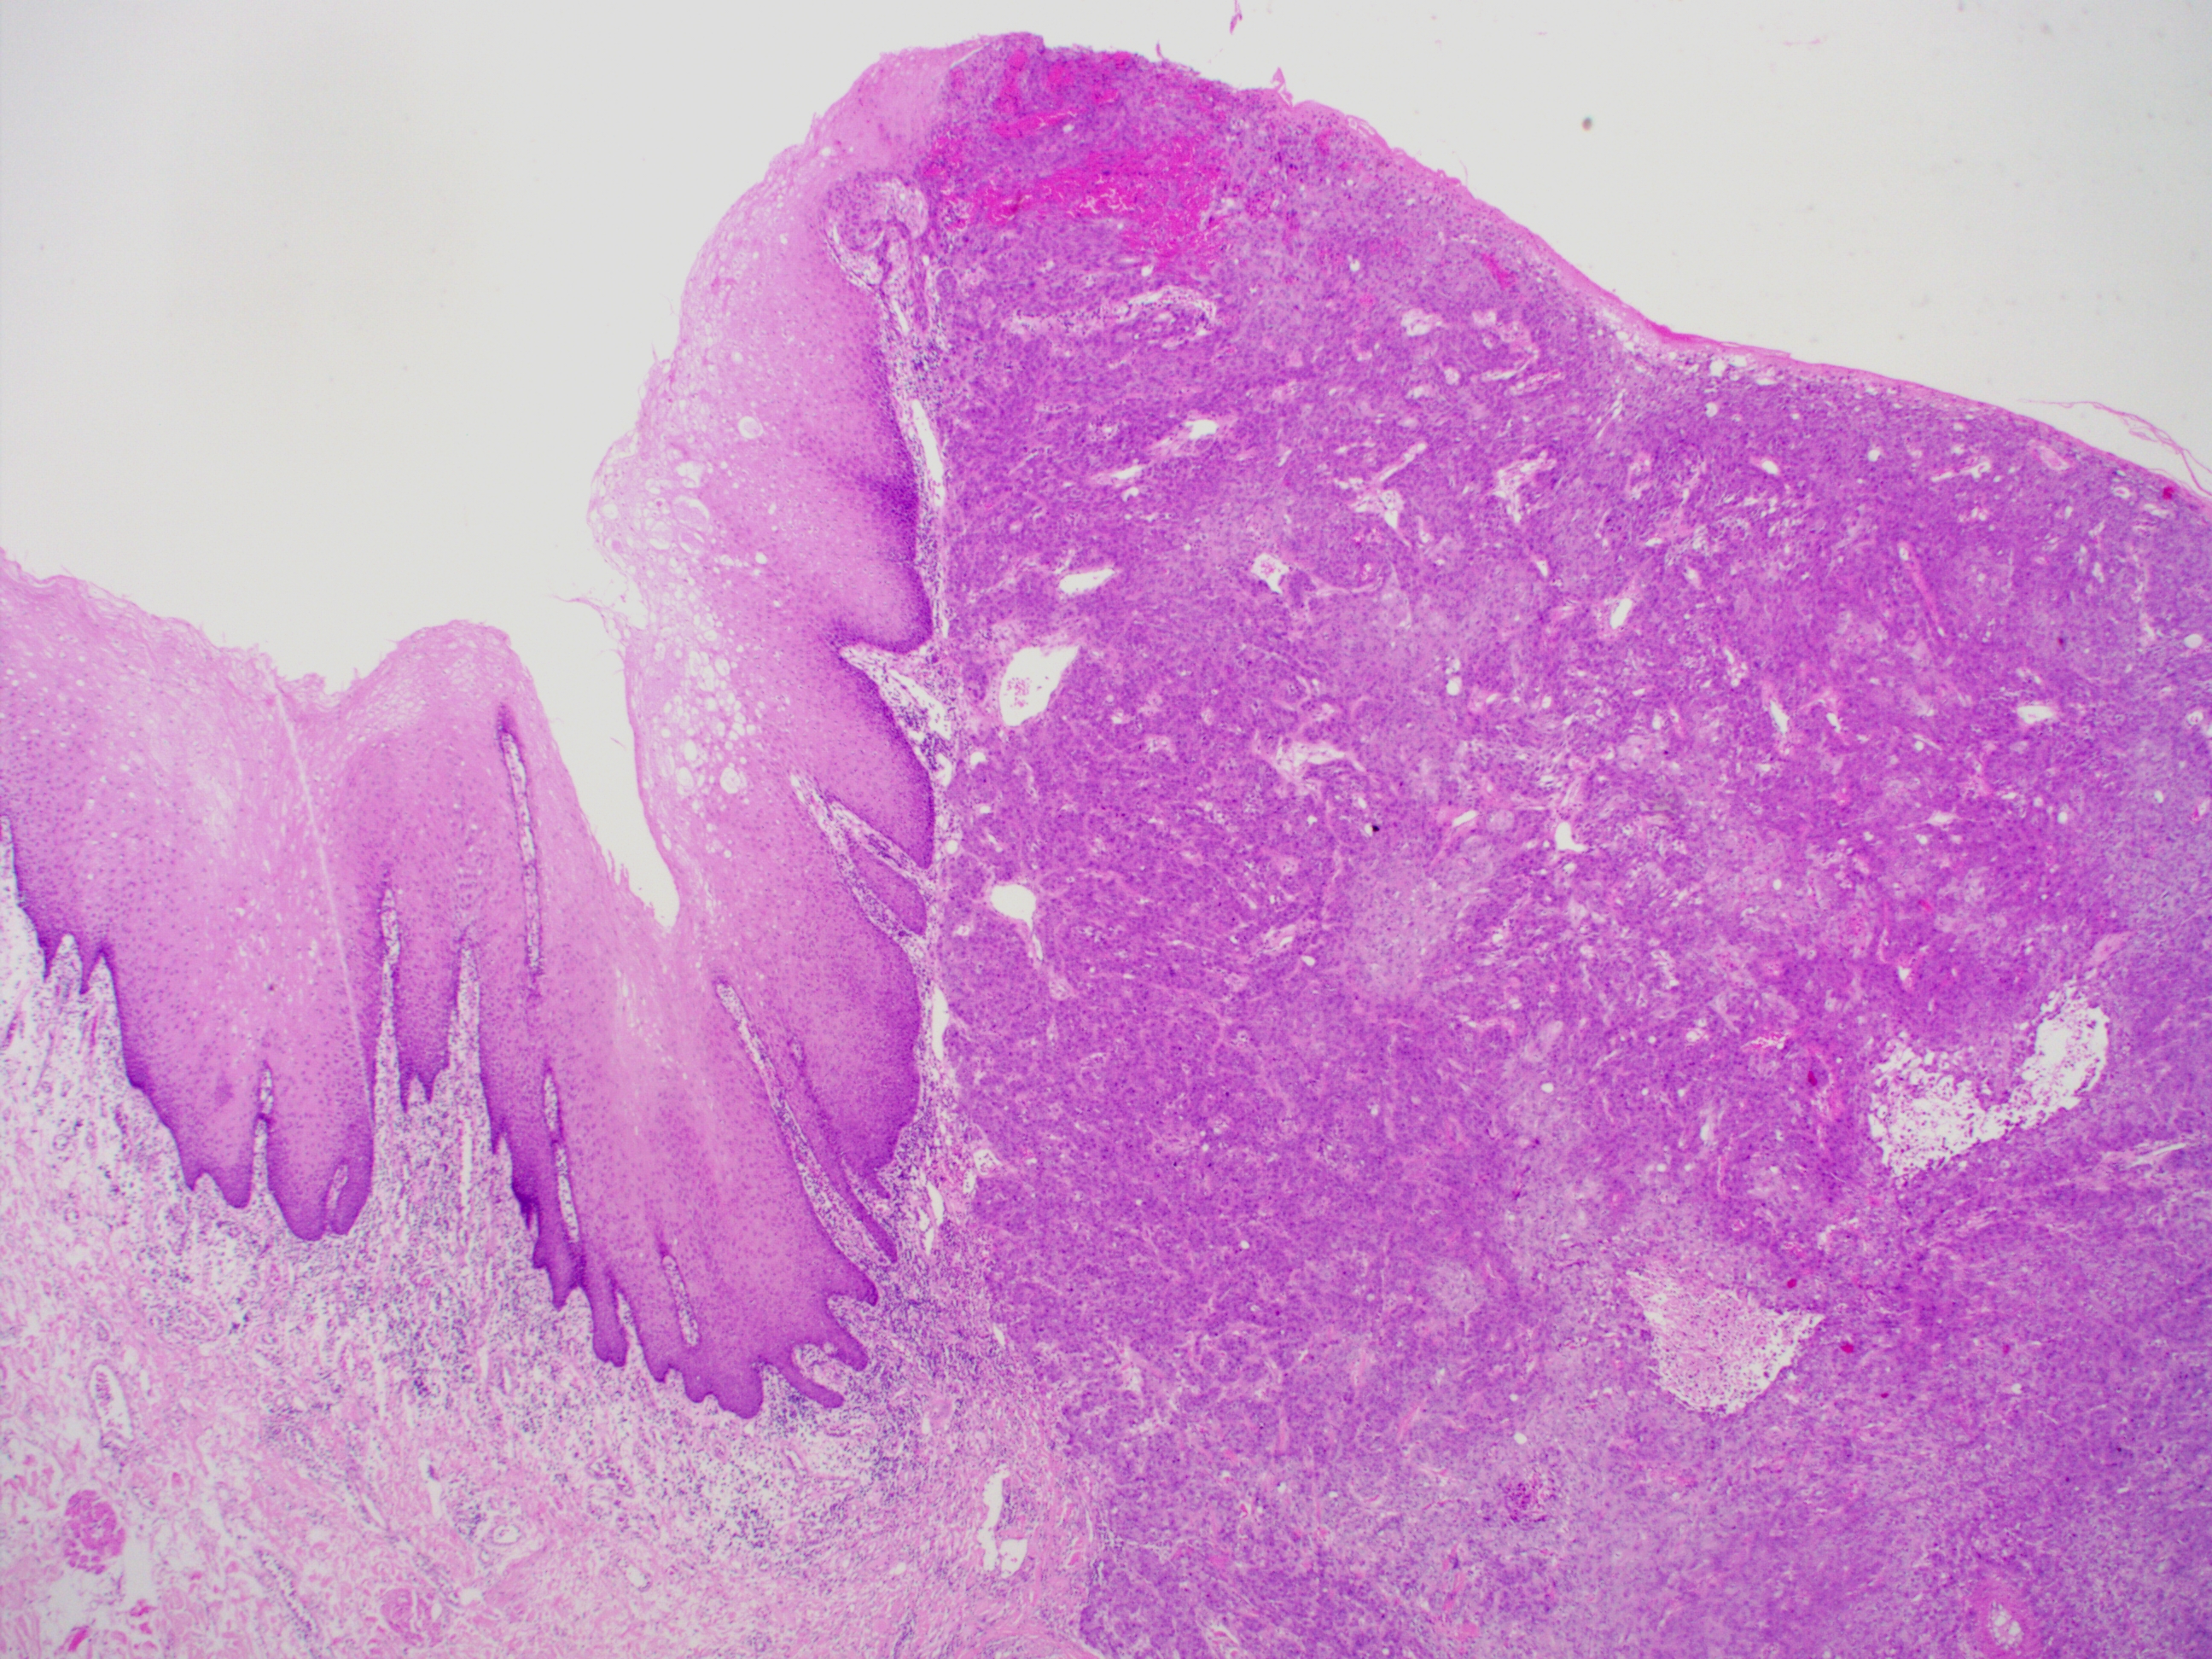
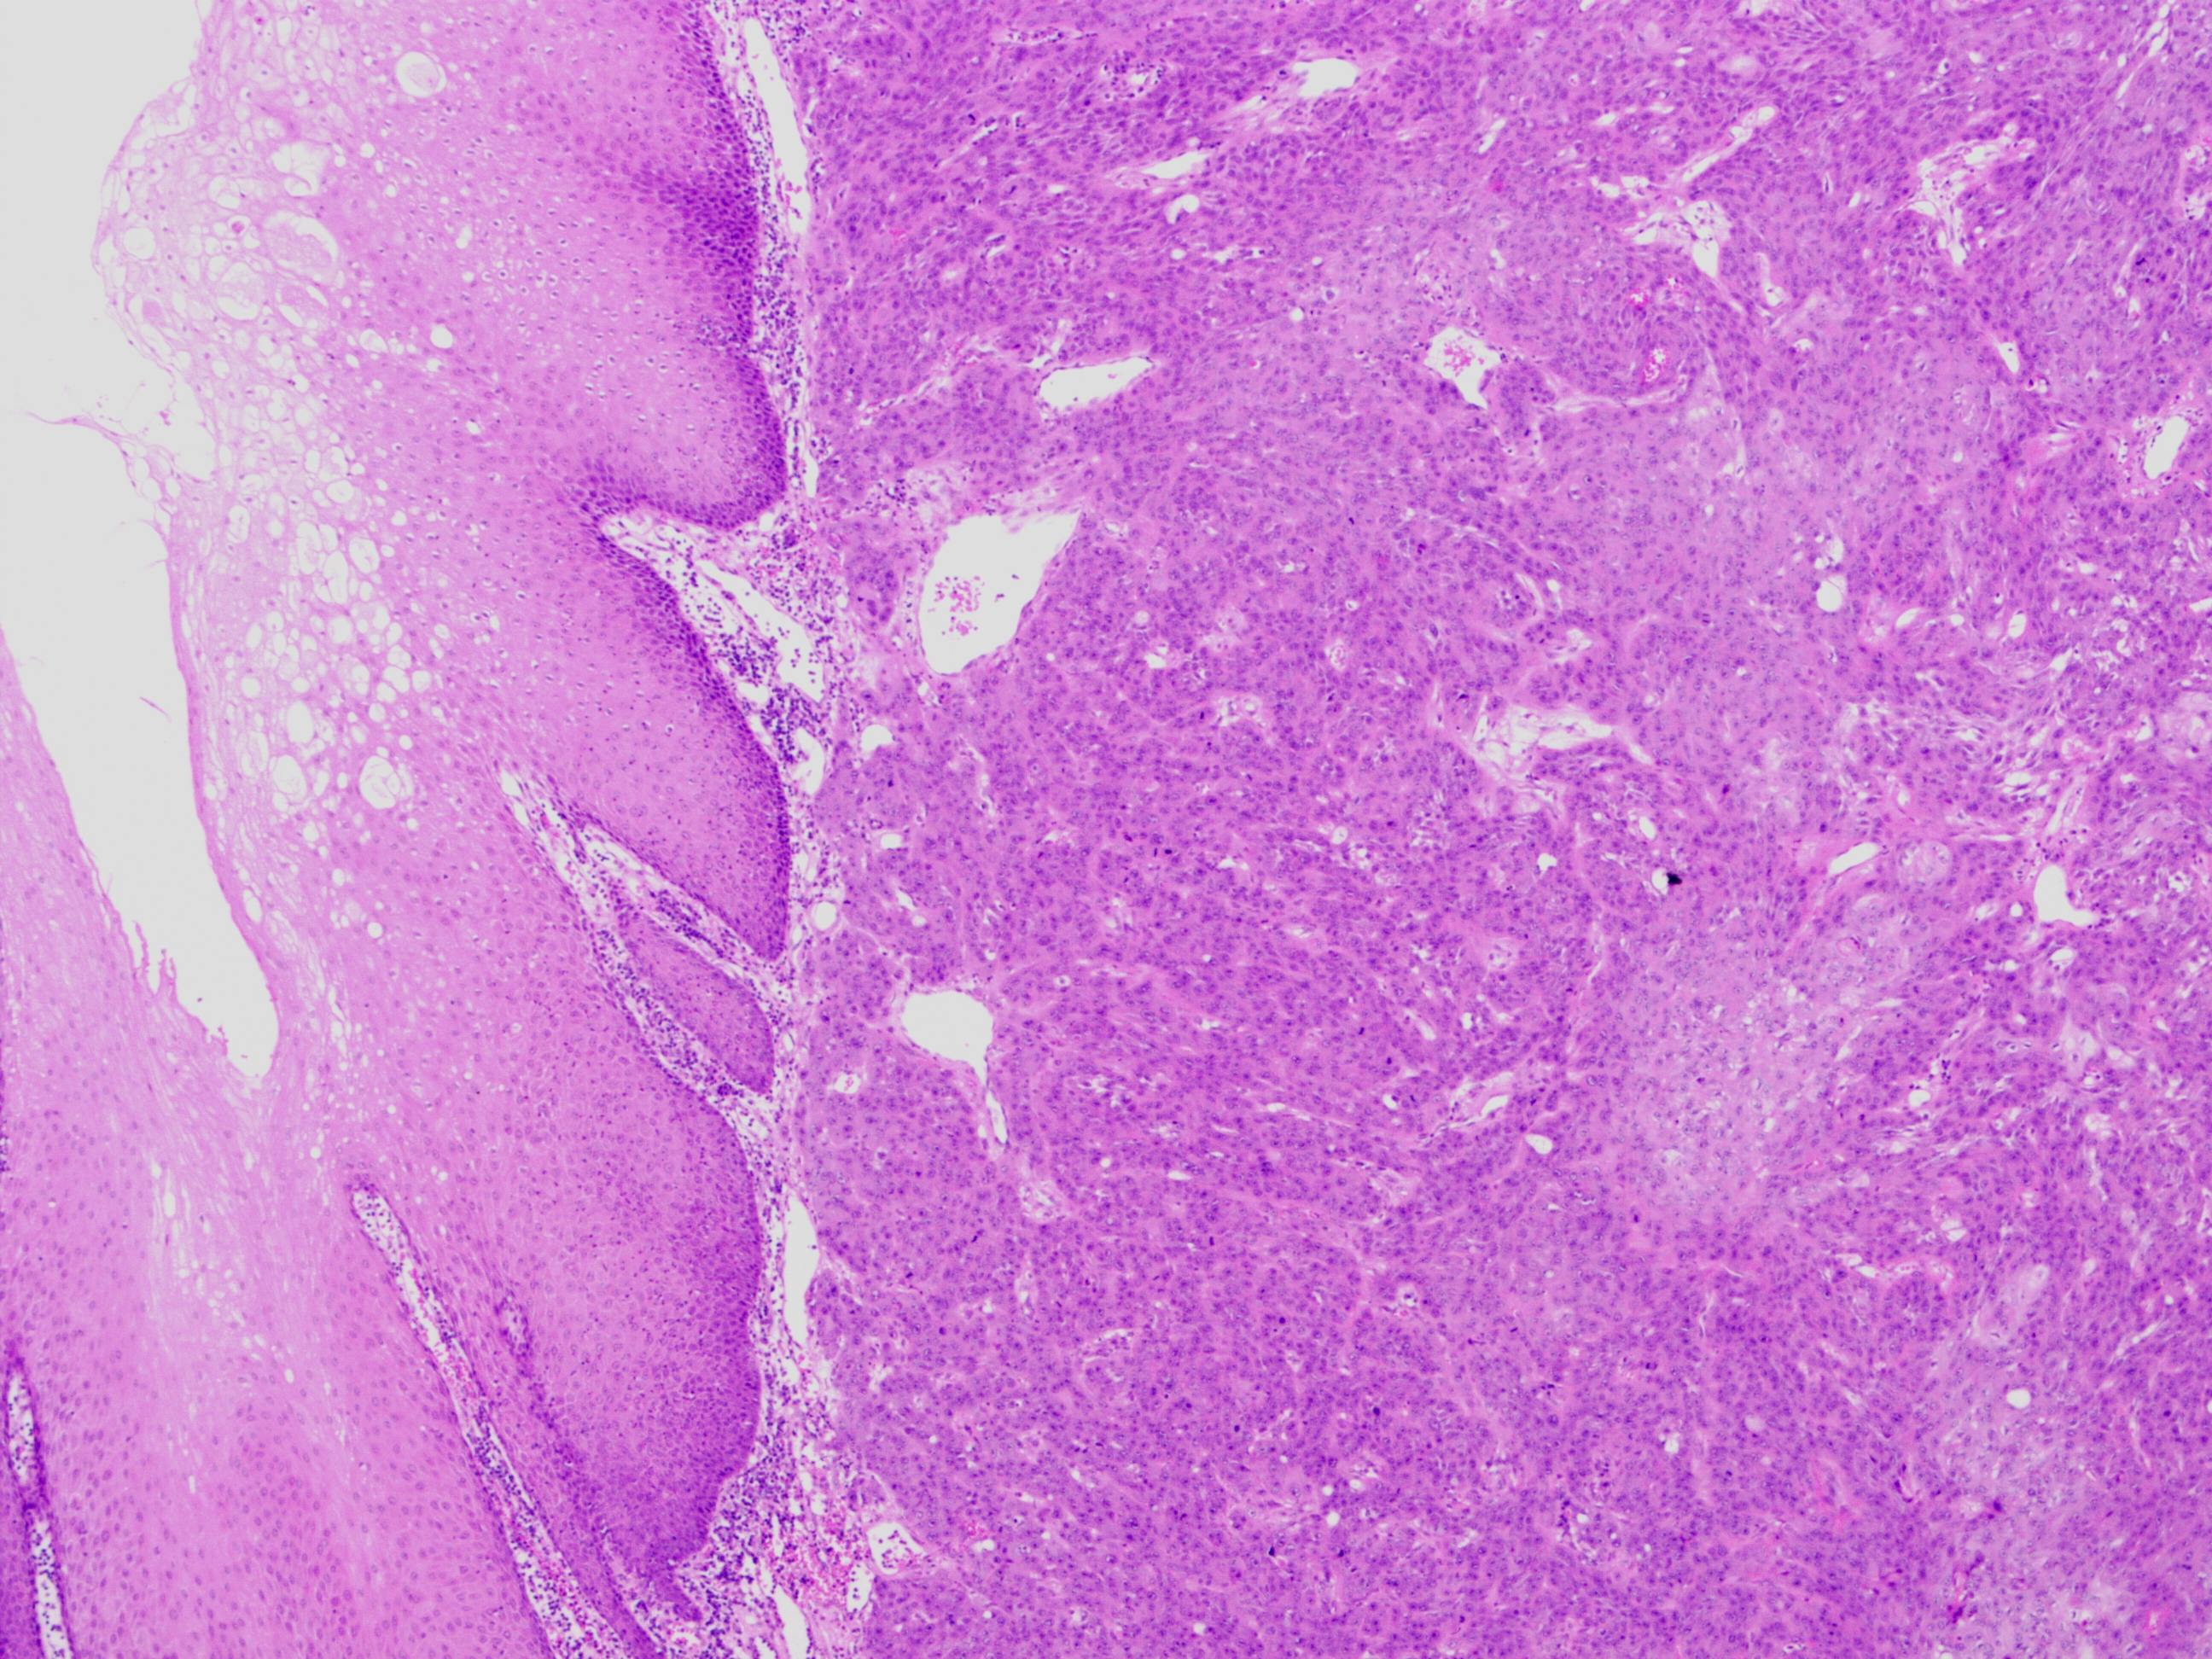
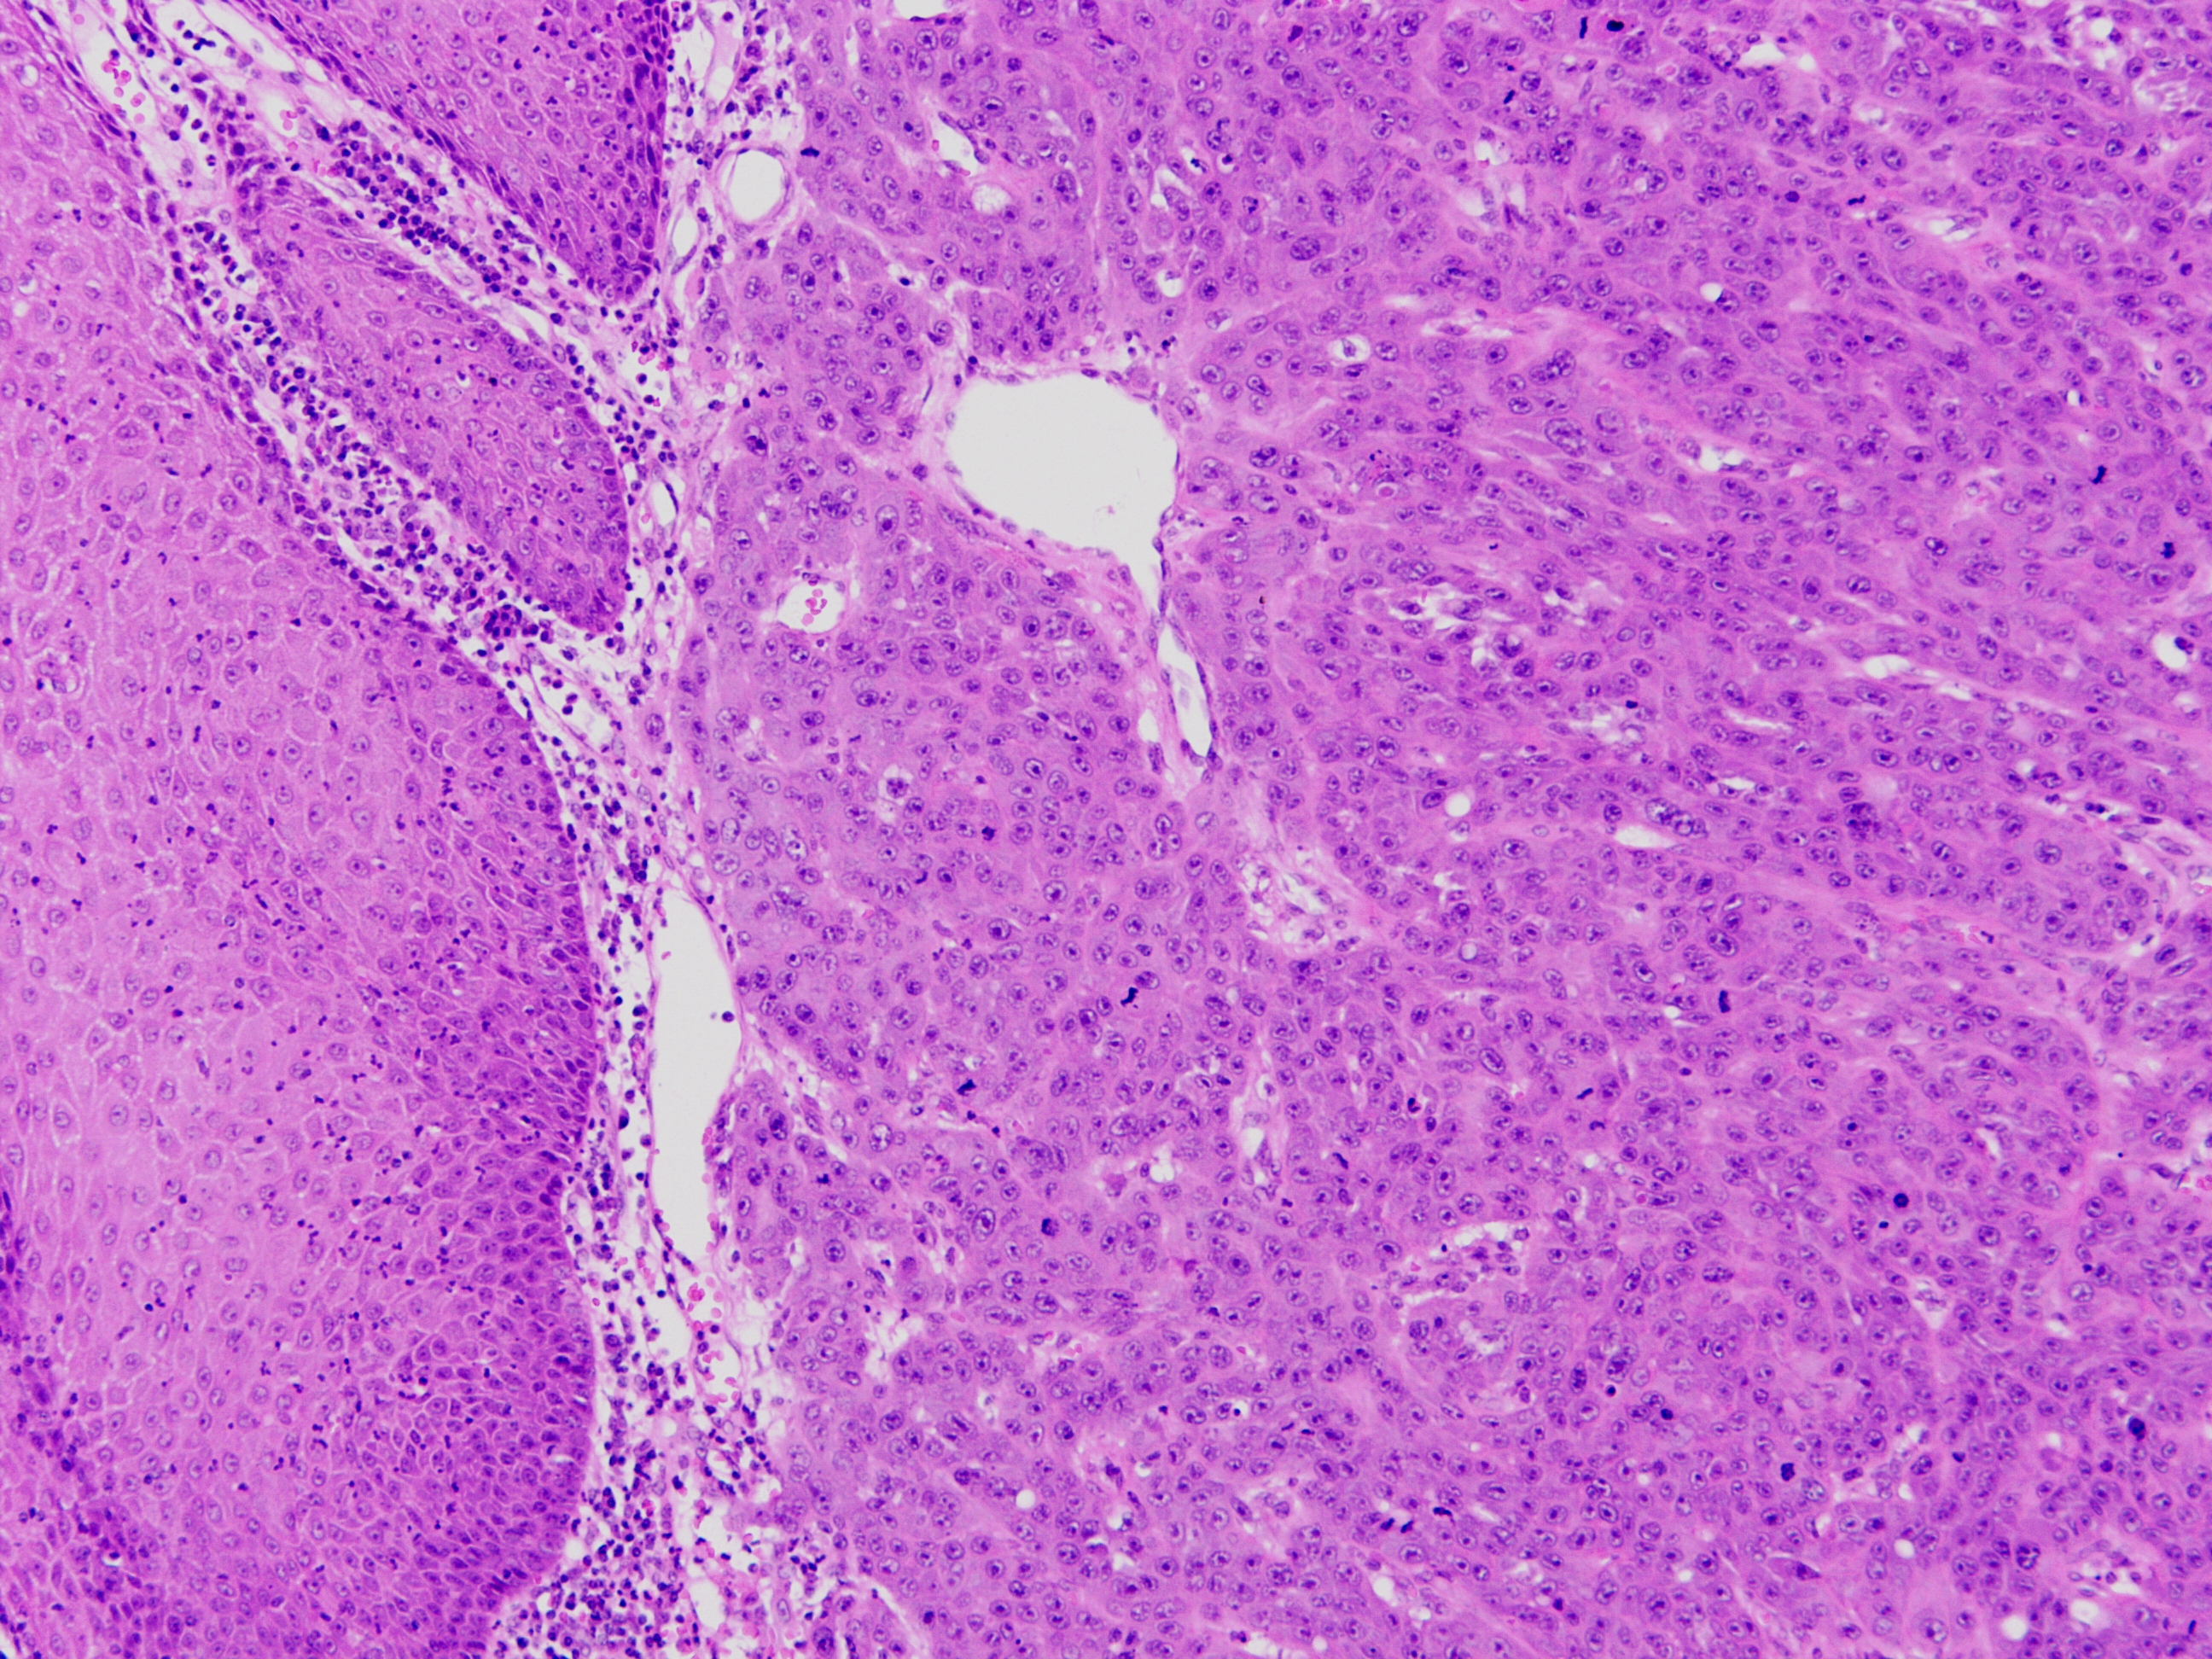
Three views of one area at ×20, ×40 and ×100, in that order: a lesion removed from the gingiva or jaw, stained with H&E, showing the tumor.
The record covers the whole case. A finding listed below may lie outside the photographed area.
The tumor was diagnosed as squamous cell carcinoma (SCC), moderately differentiated. Recorded findings include lymph node metastasis. The record shows no perineural invasion or vascular invasion. The record gives the resection margin as clear of tumor.